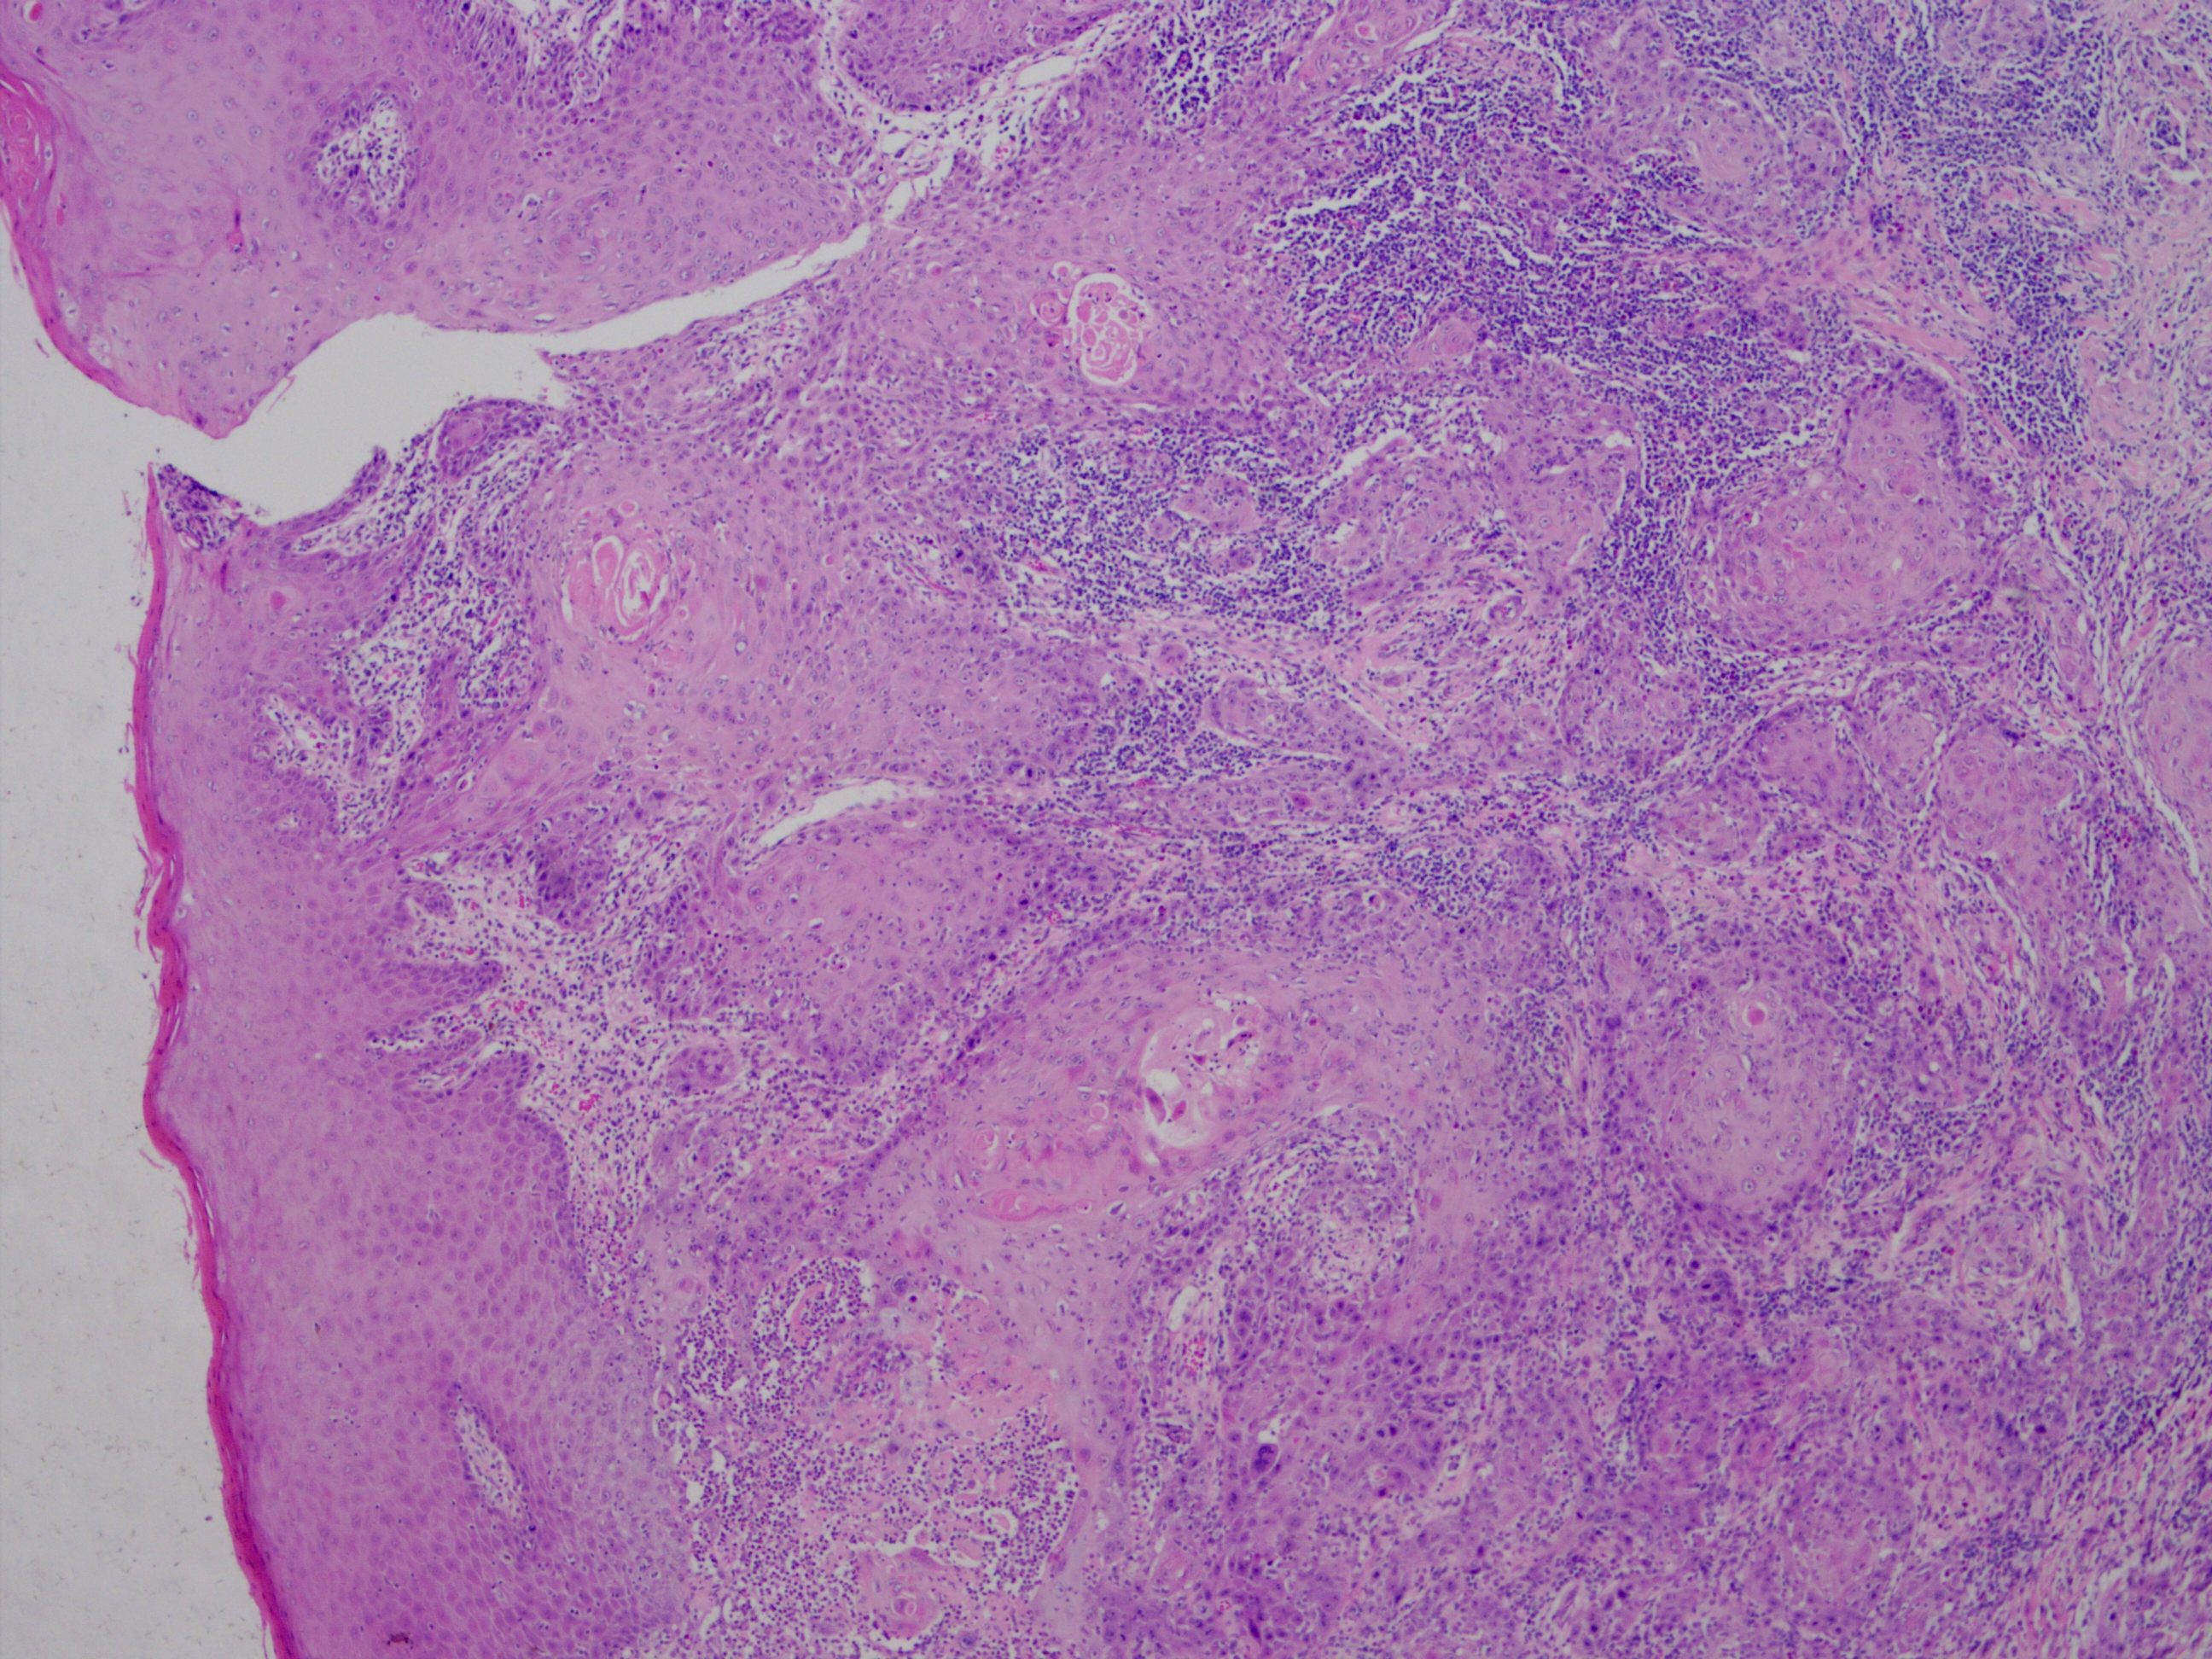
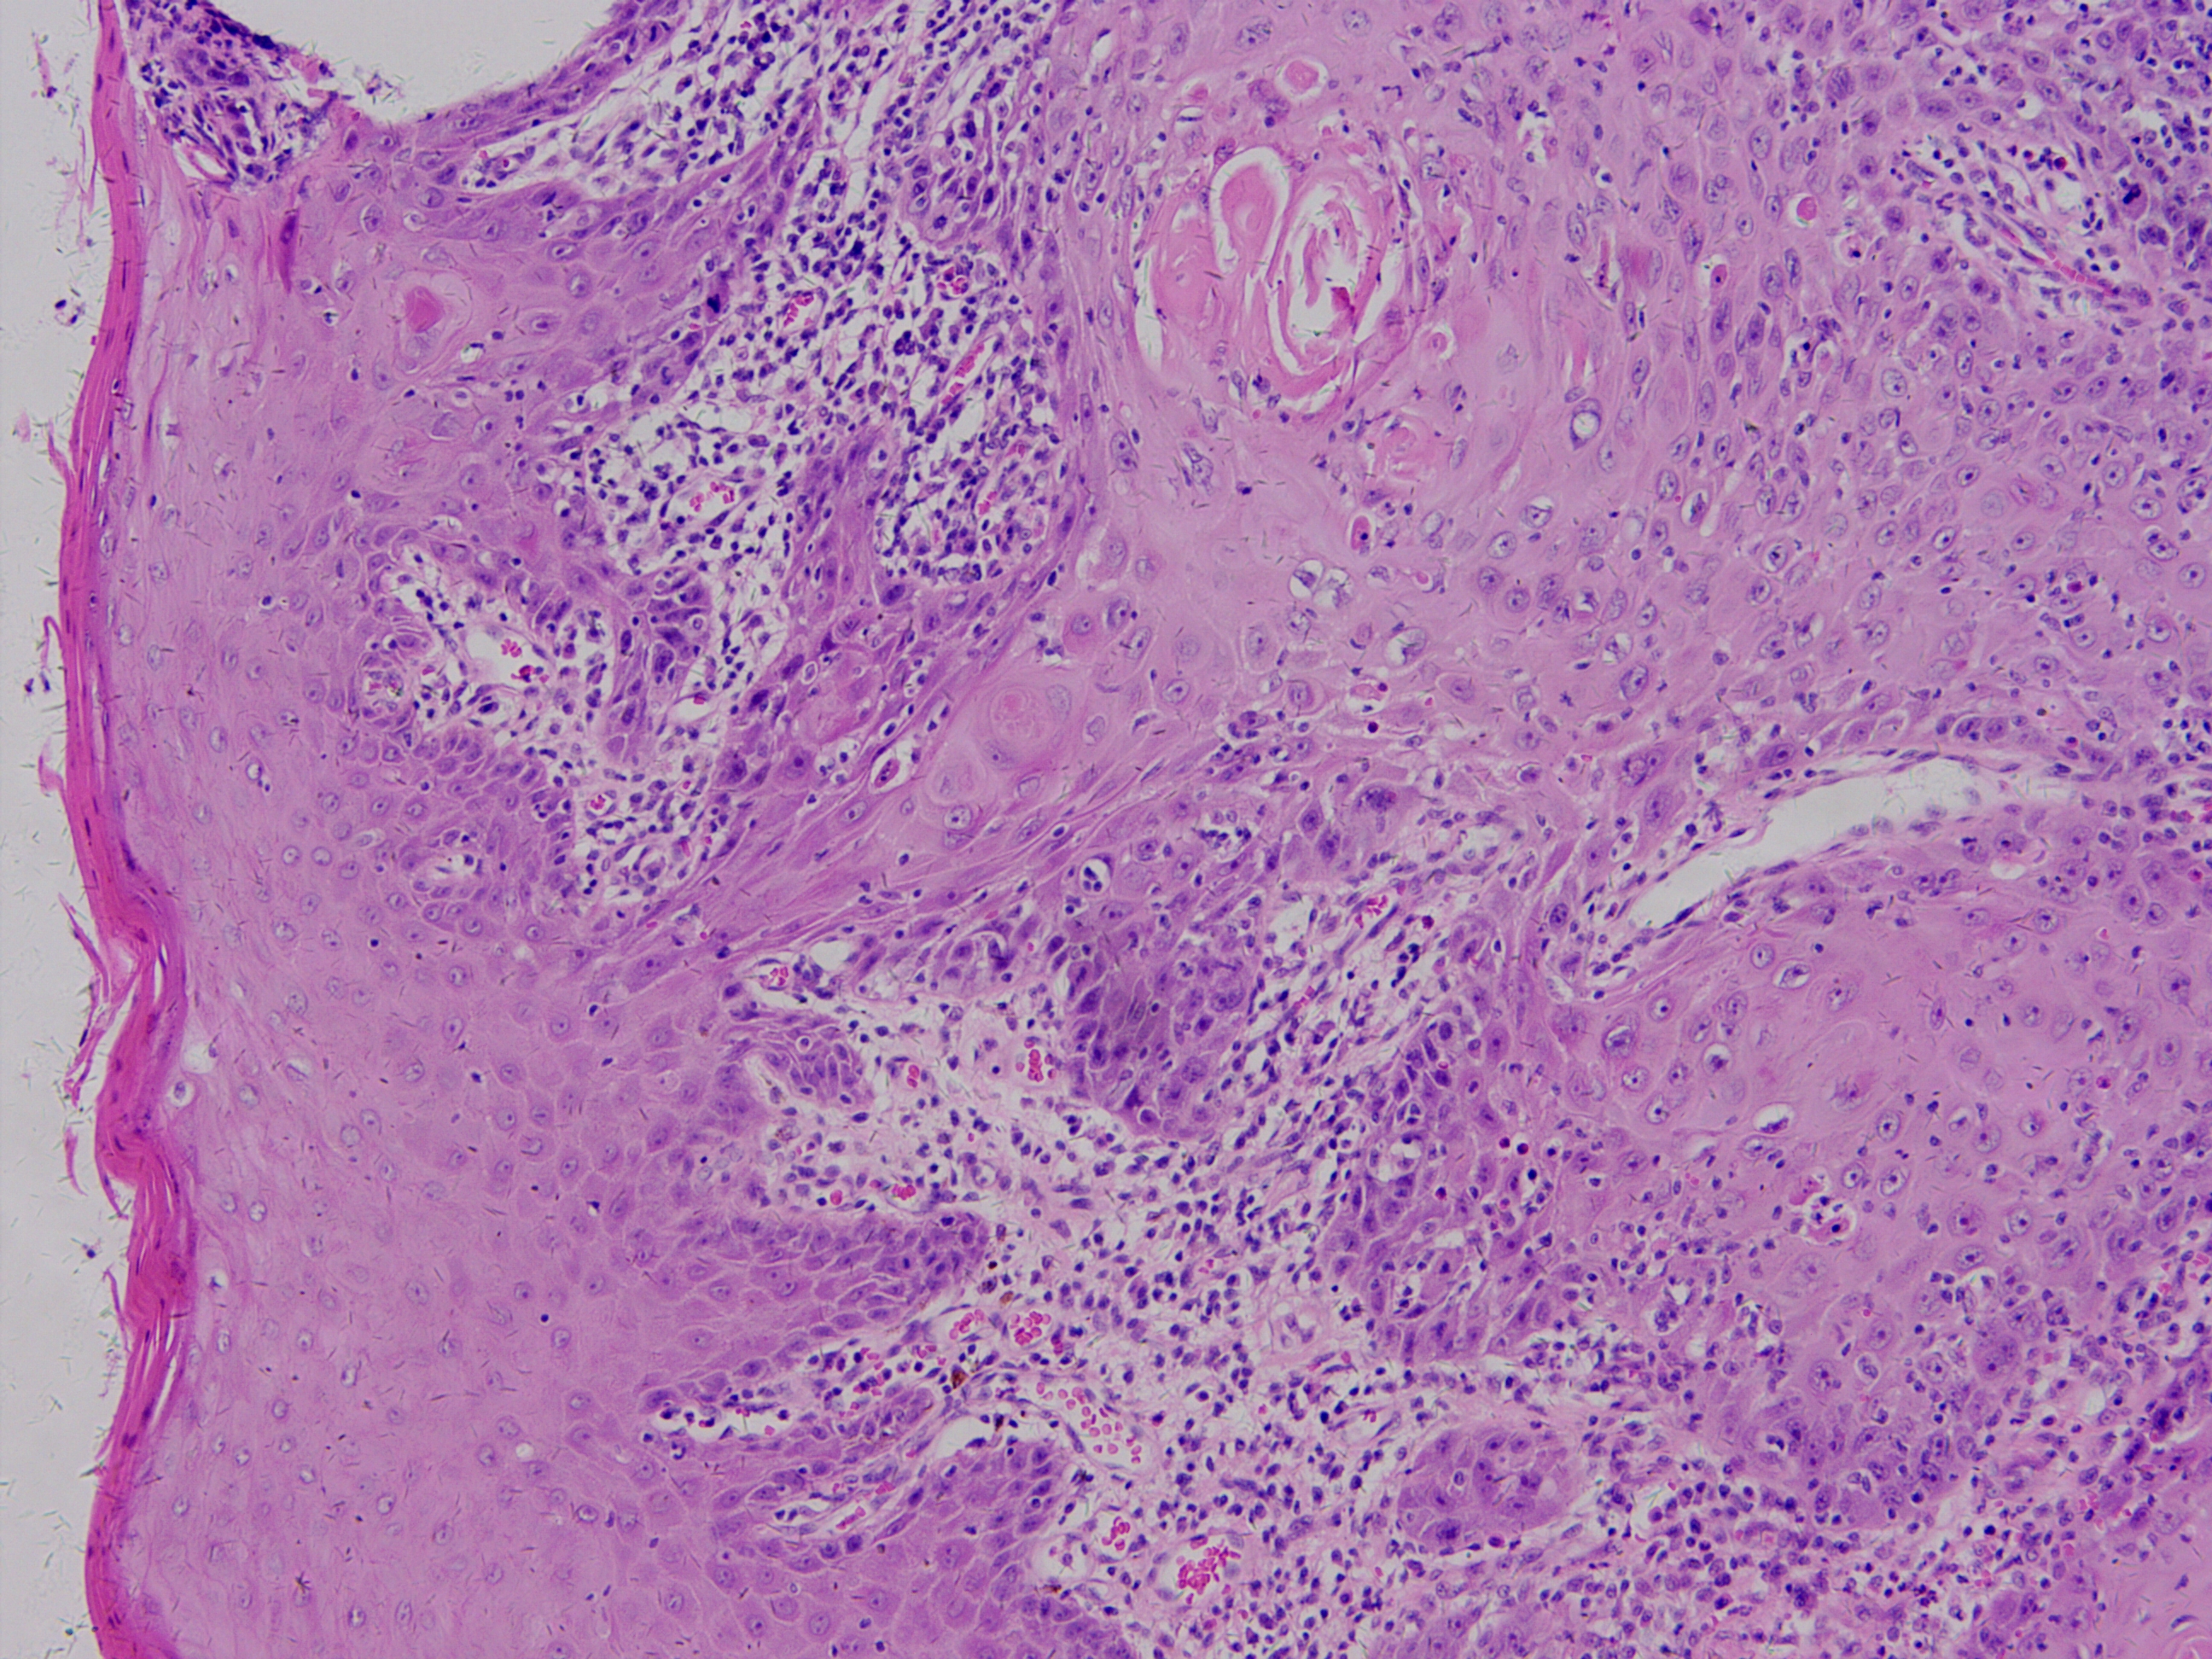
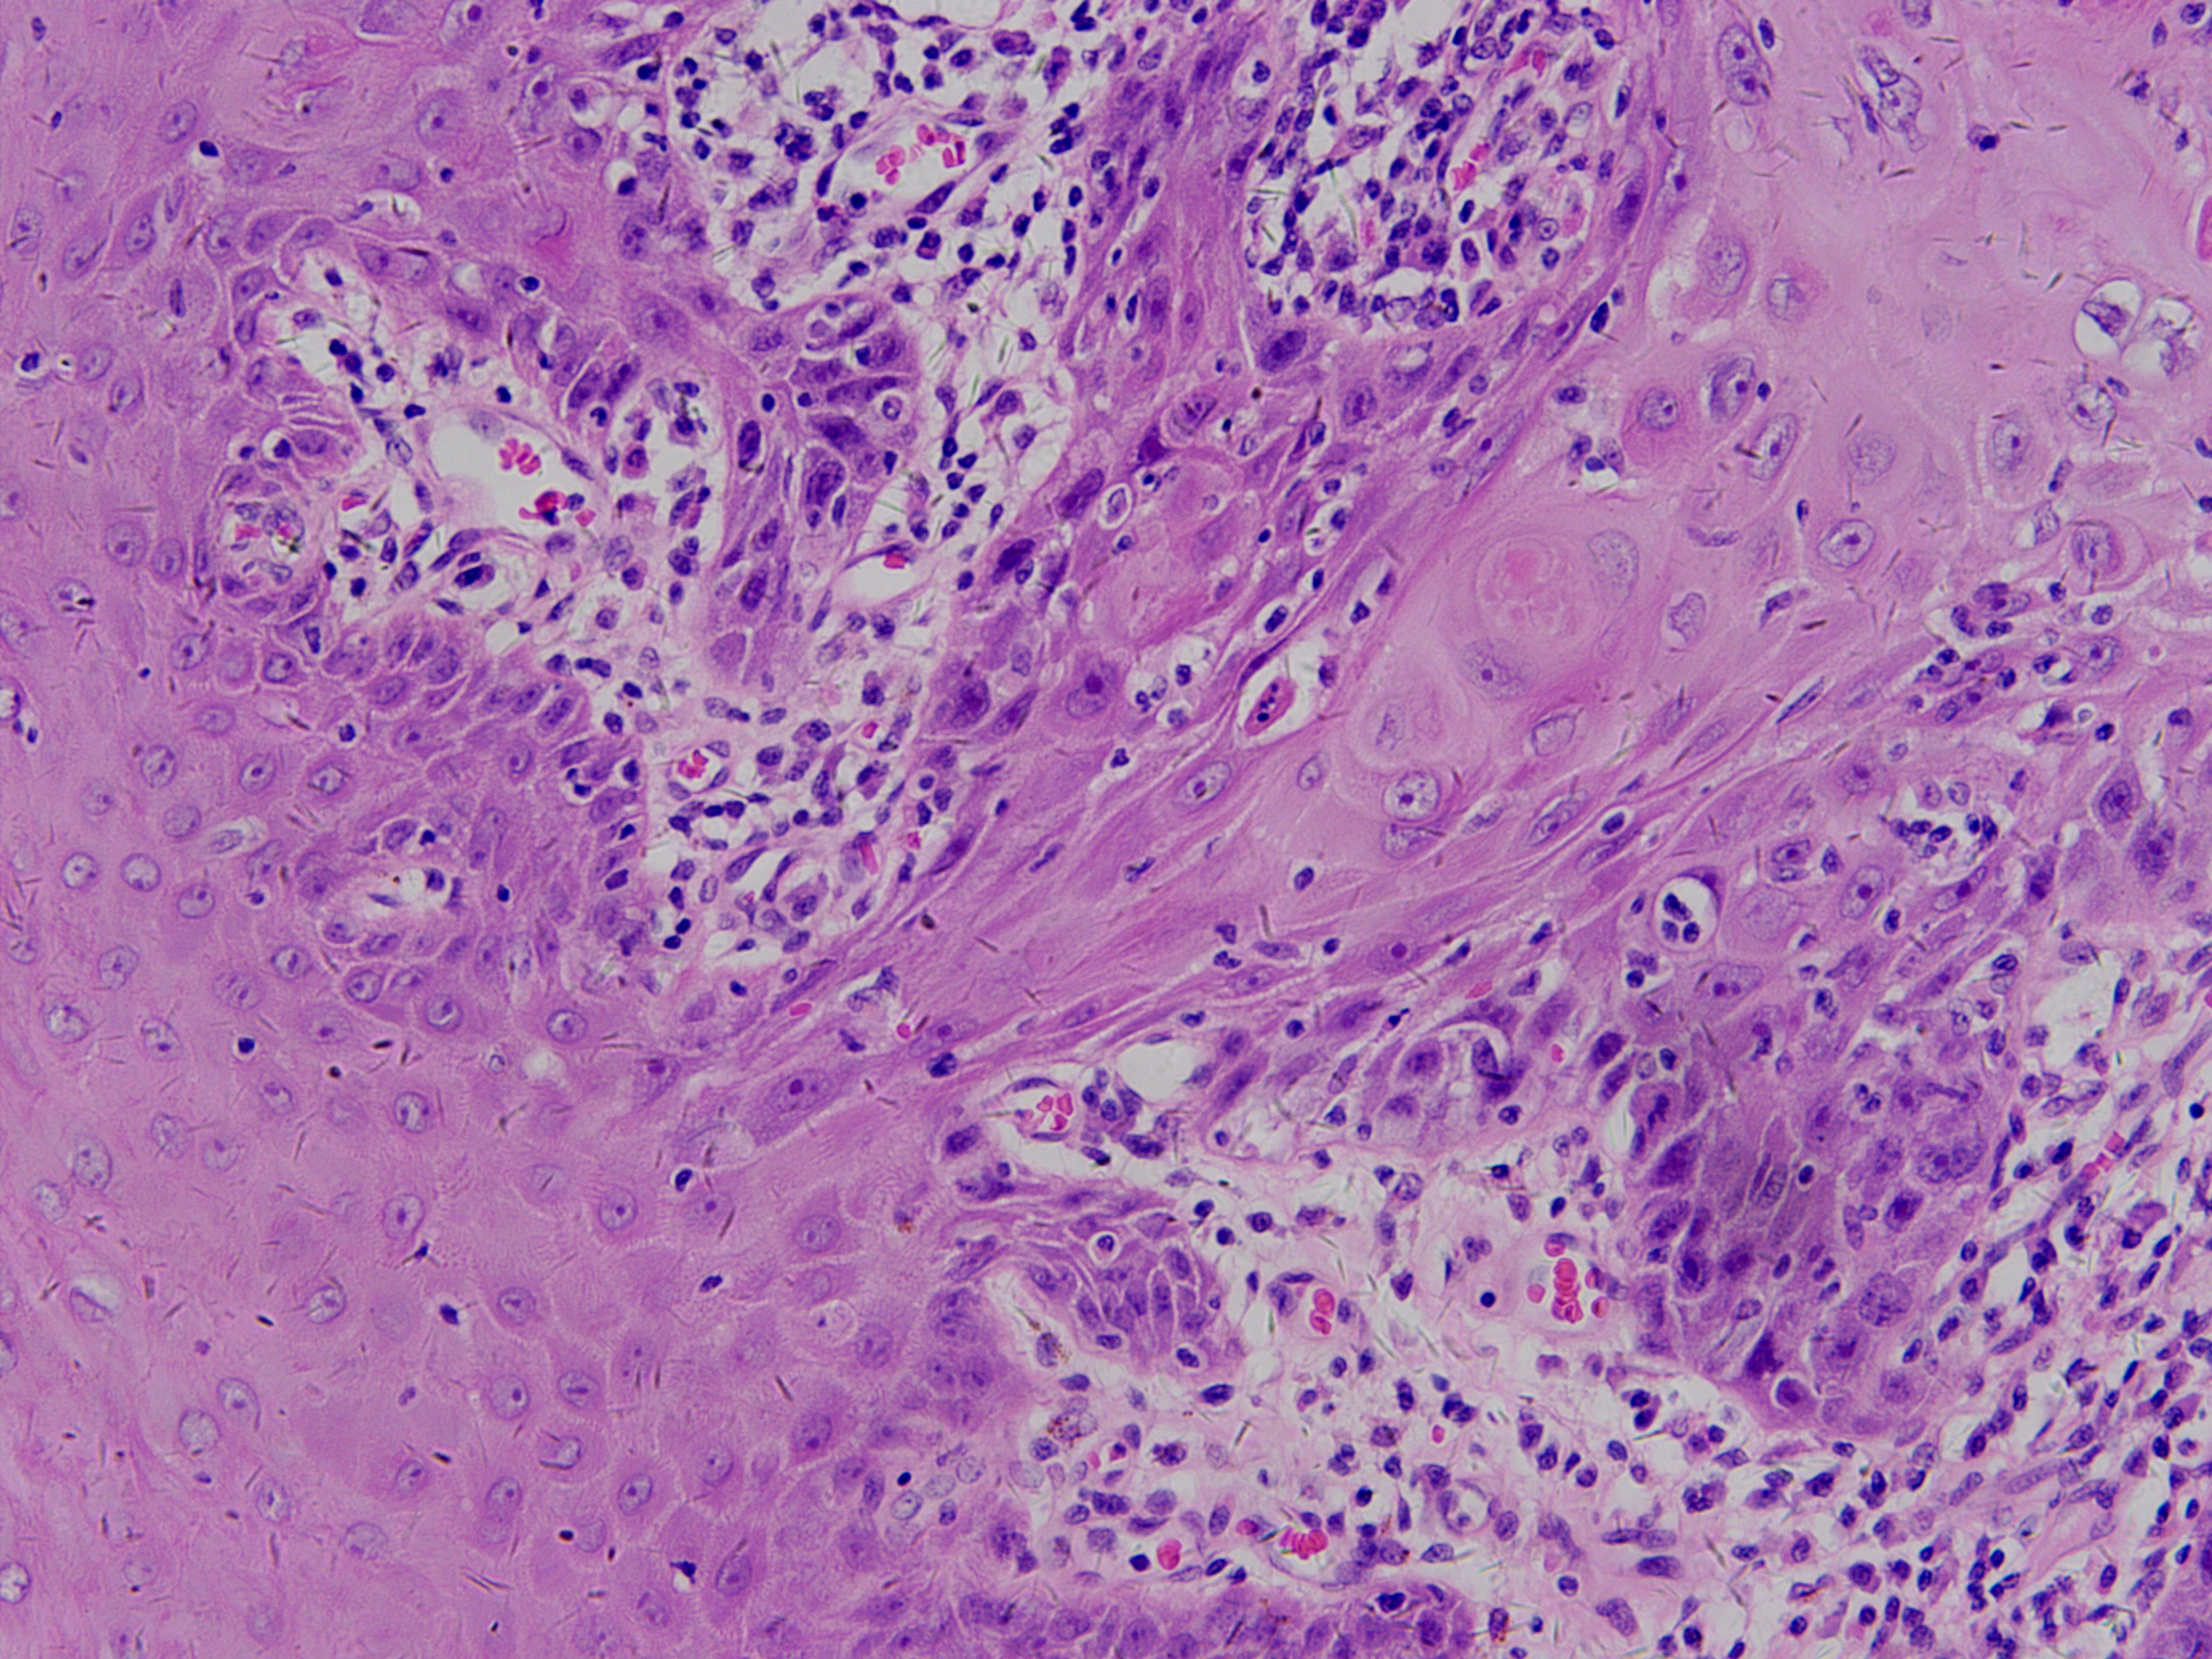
Hematoxylin and eosin section from the gingiva or jaw, with the tumor photographed through the microscope at total magnifications of 40×, 100× and 200×, in that order.
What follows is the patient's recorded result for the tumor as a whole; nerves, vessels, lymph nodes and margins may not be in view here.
The recorded diagnosis is moderately differentiated squamous cell carcinoma (G2). The record also documents regional lymph node metastasis. No evidence of perineural invasion or vascular invasion is recorded. The surgical margin was recorded as clear of tumor.